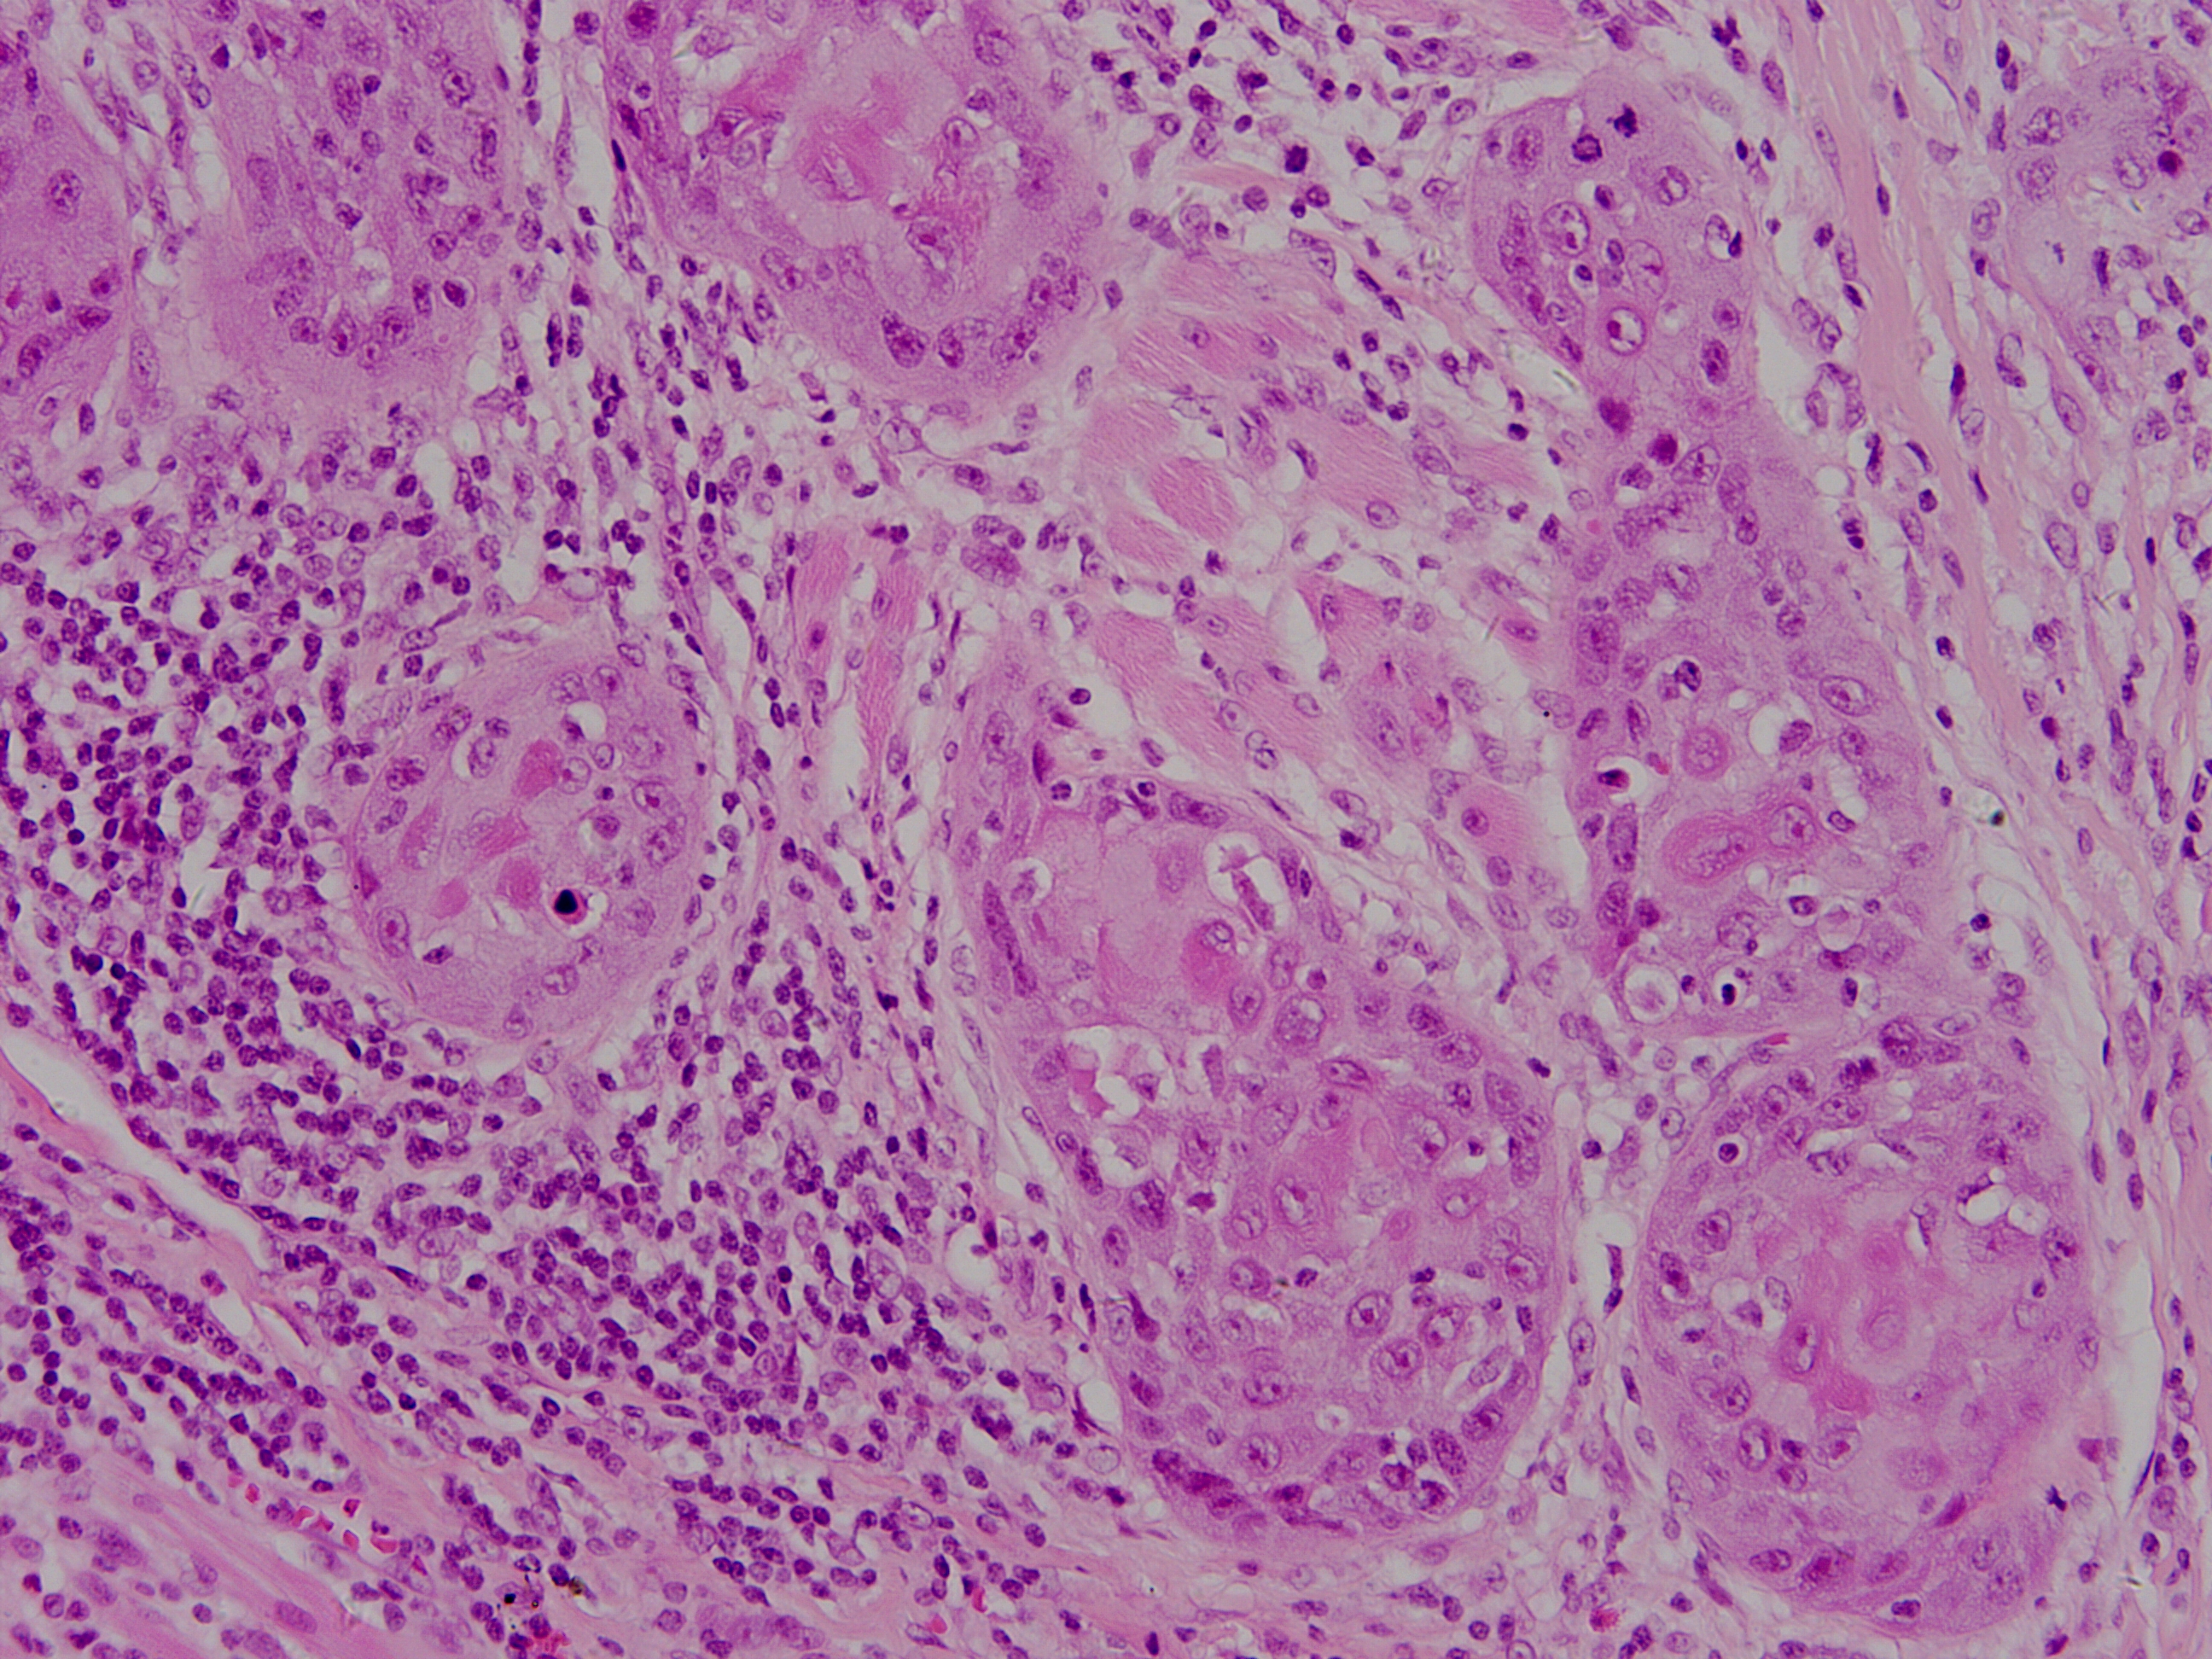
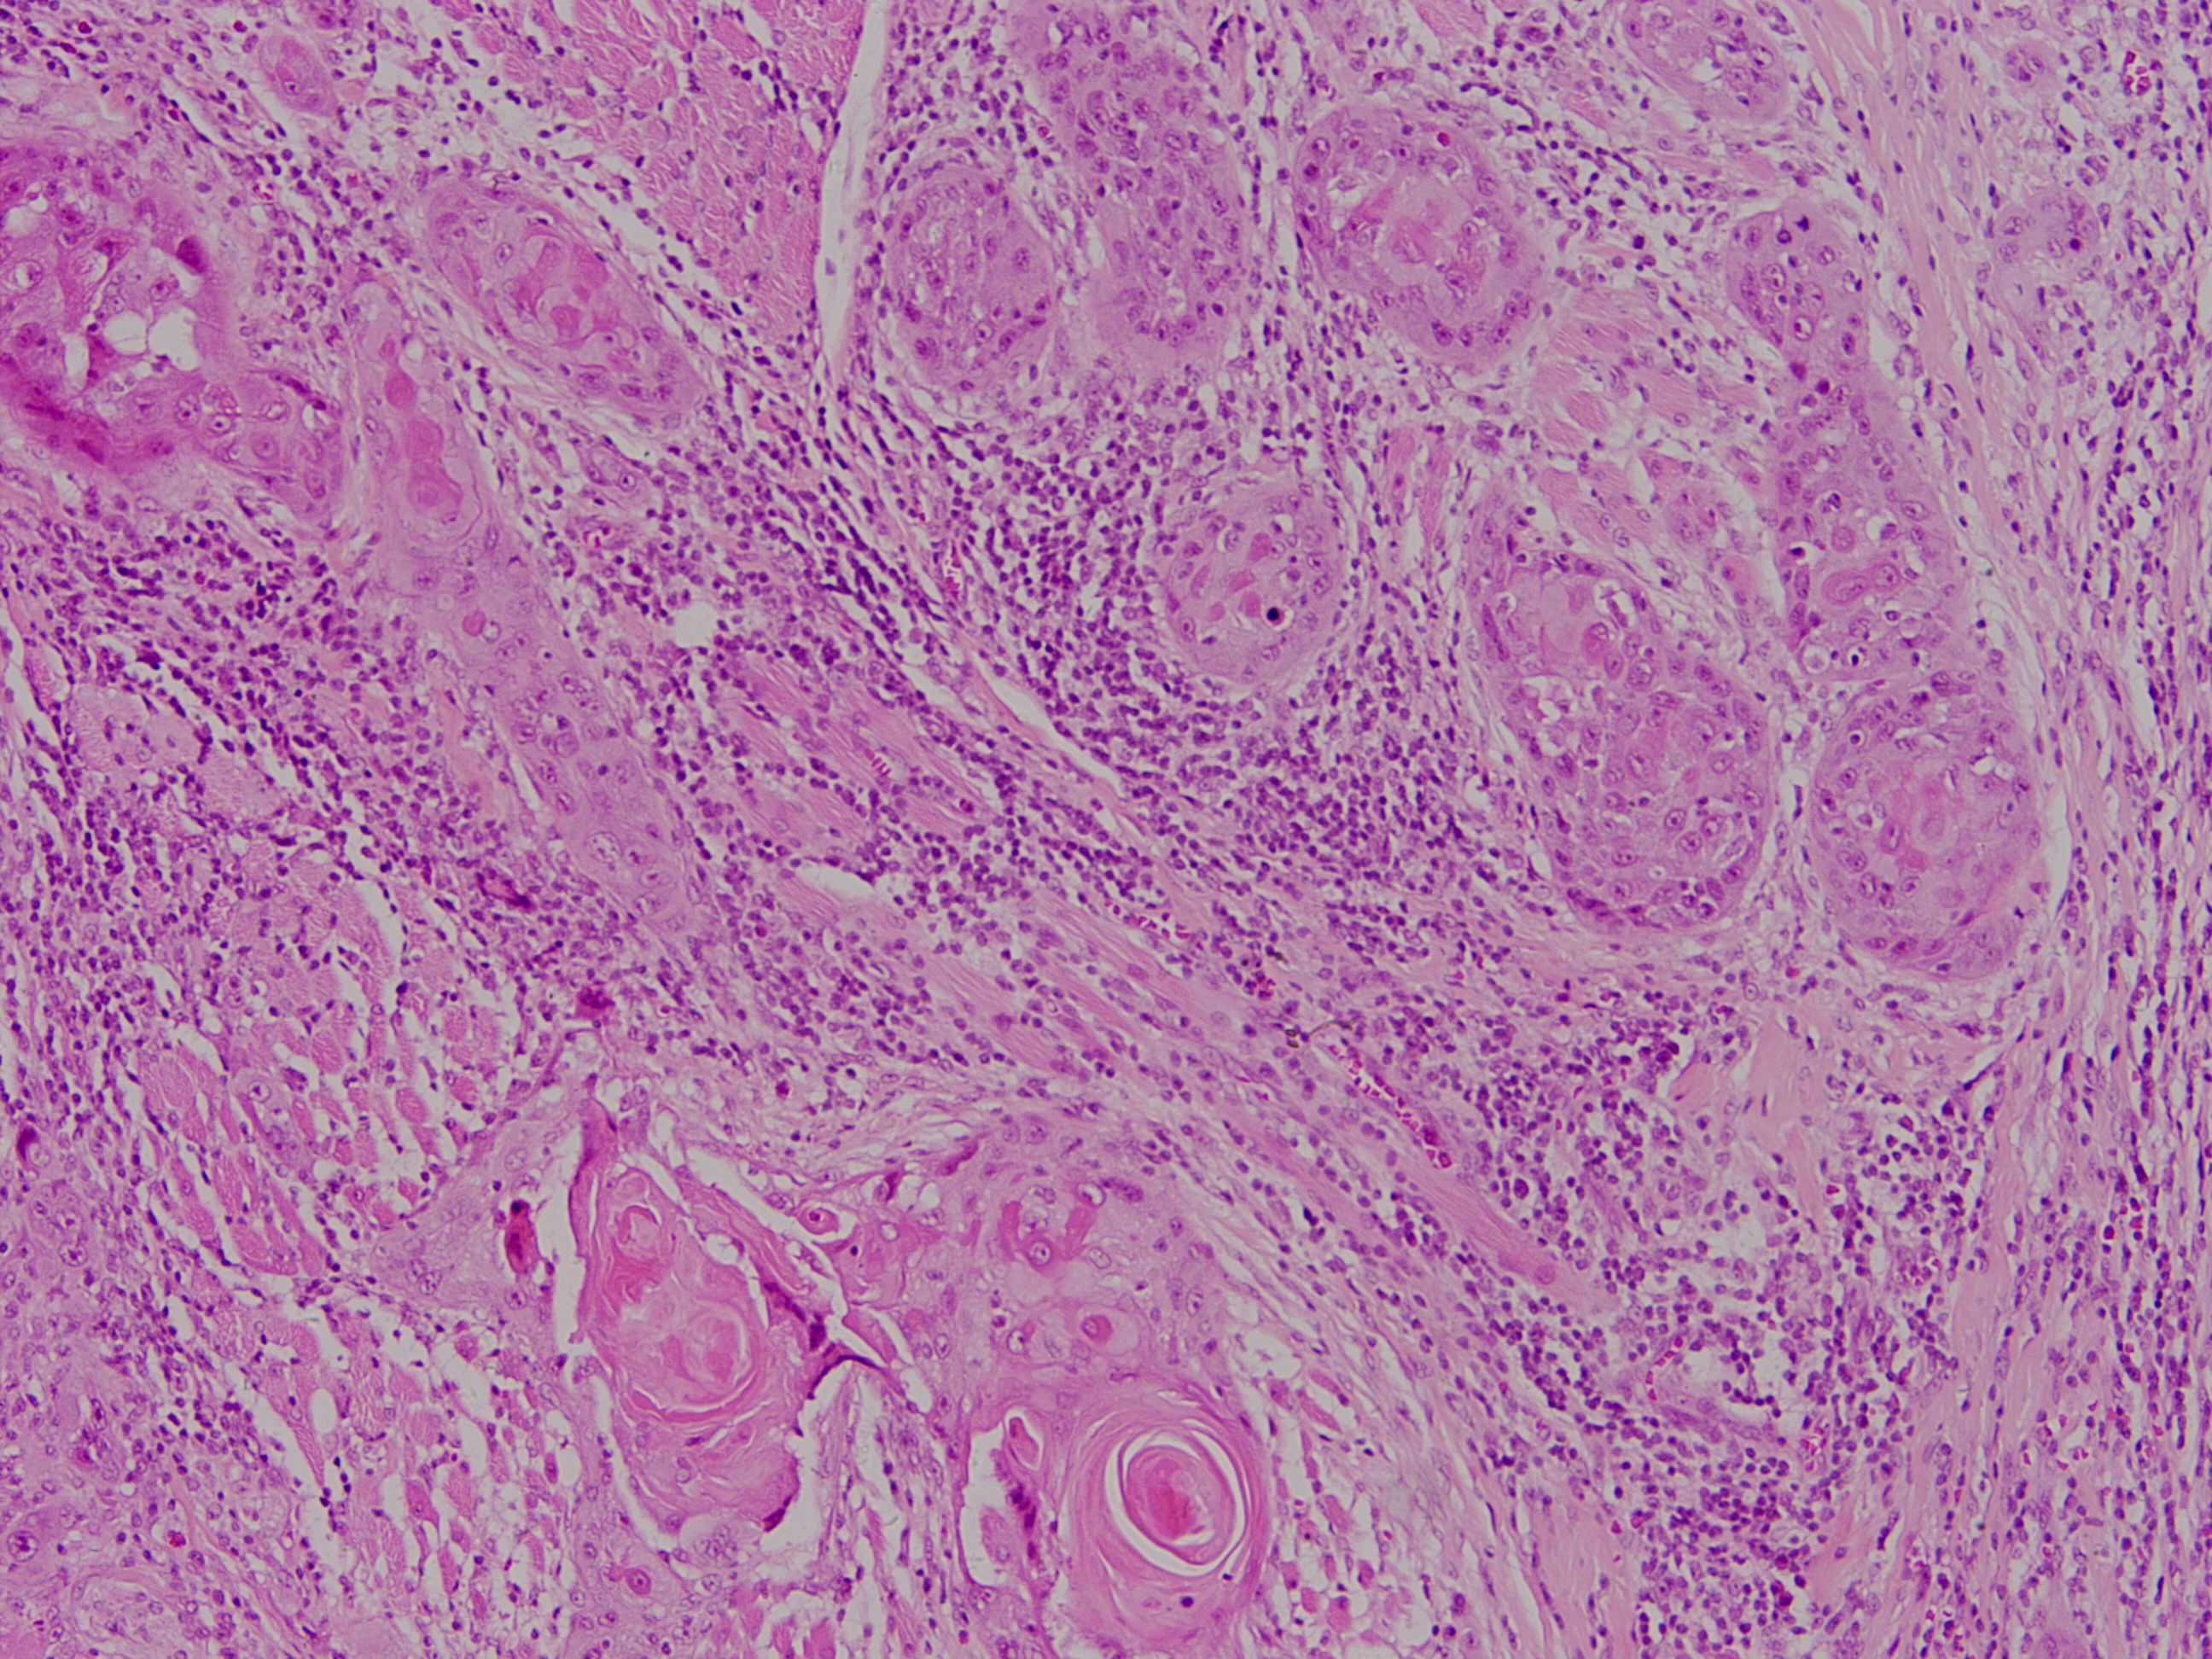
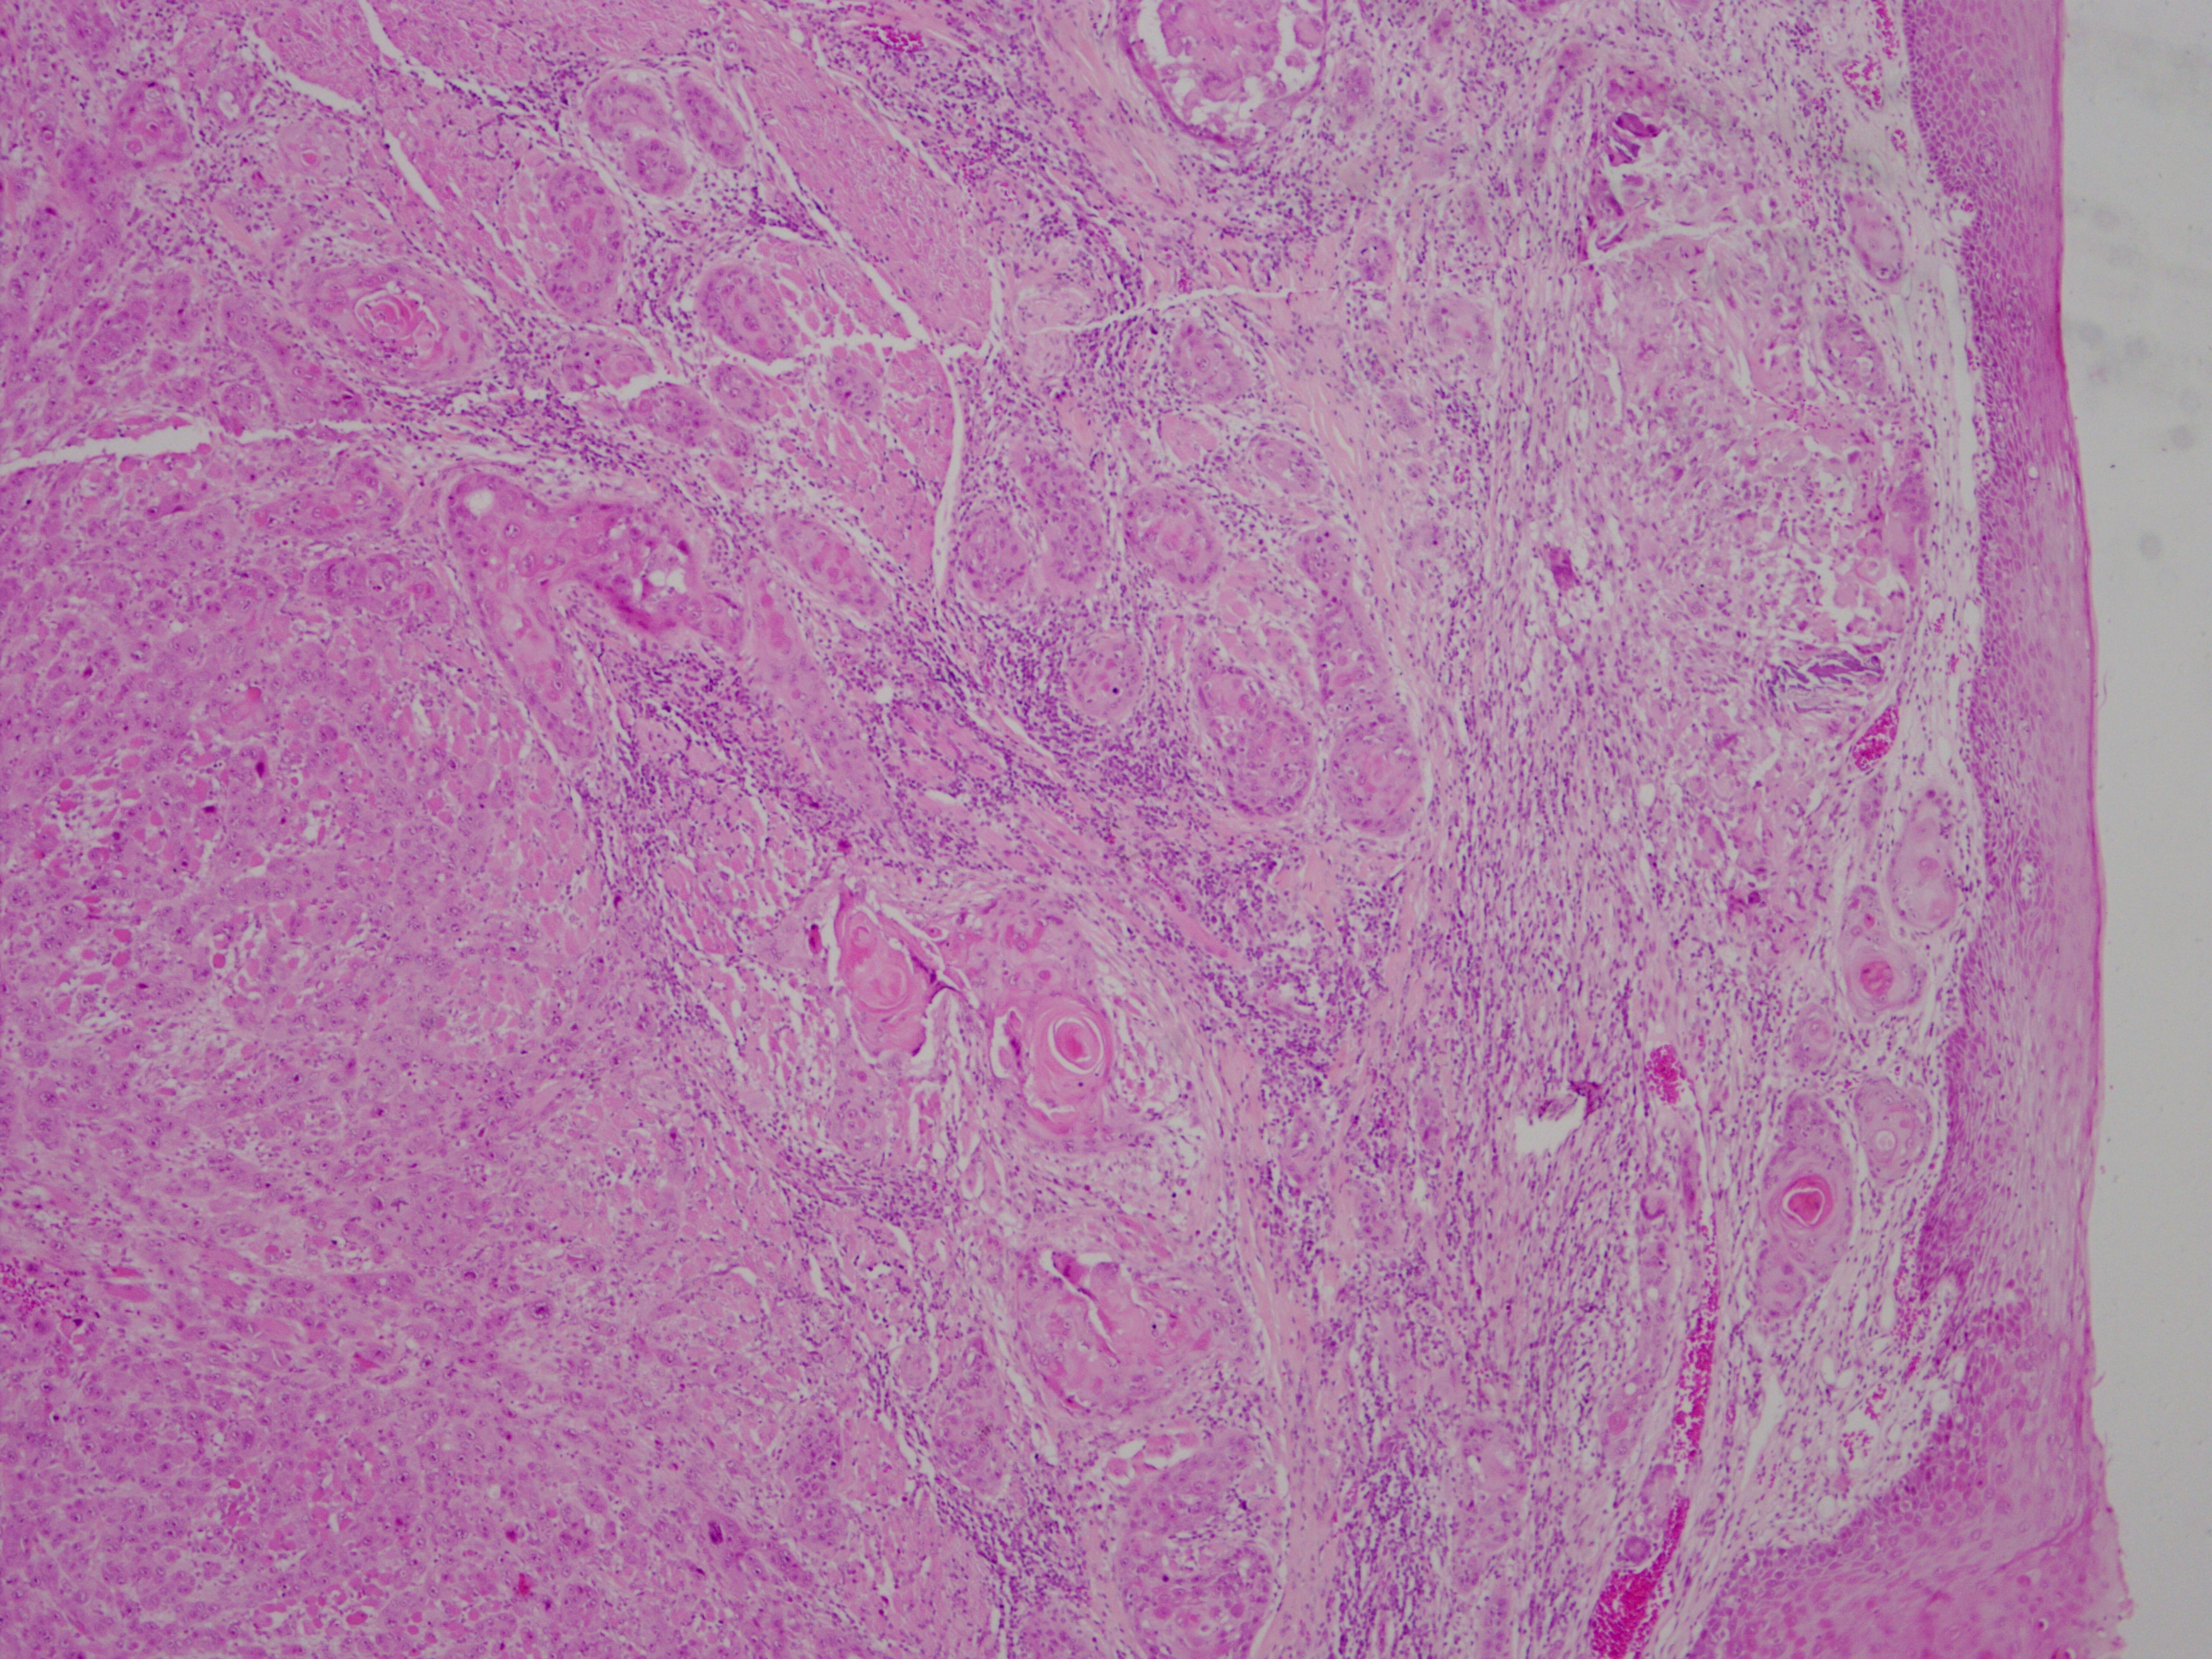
Three views of one area using 20x, 10x and 4x objectives, in that order: a lesion removed from the tongue, stained with H&E, showing the lesion.
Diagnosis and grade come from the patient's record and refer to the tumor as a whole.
Pathology gave a diagnosis of moderately differentiated oral squamous cell carcinoma.